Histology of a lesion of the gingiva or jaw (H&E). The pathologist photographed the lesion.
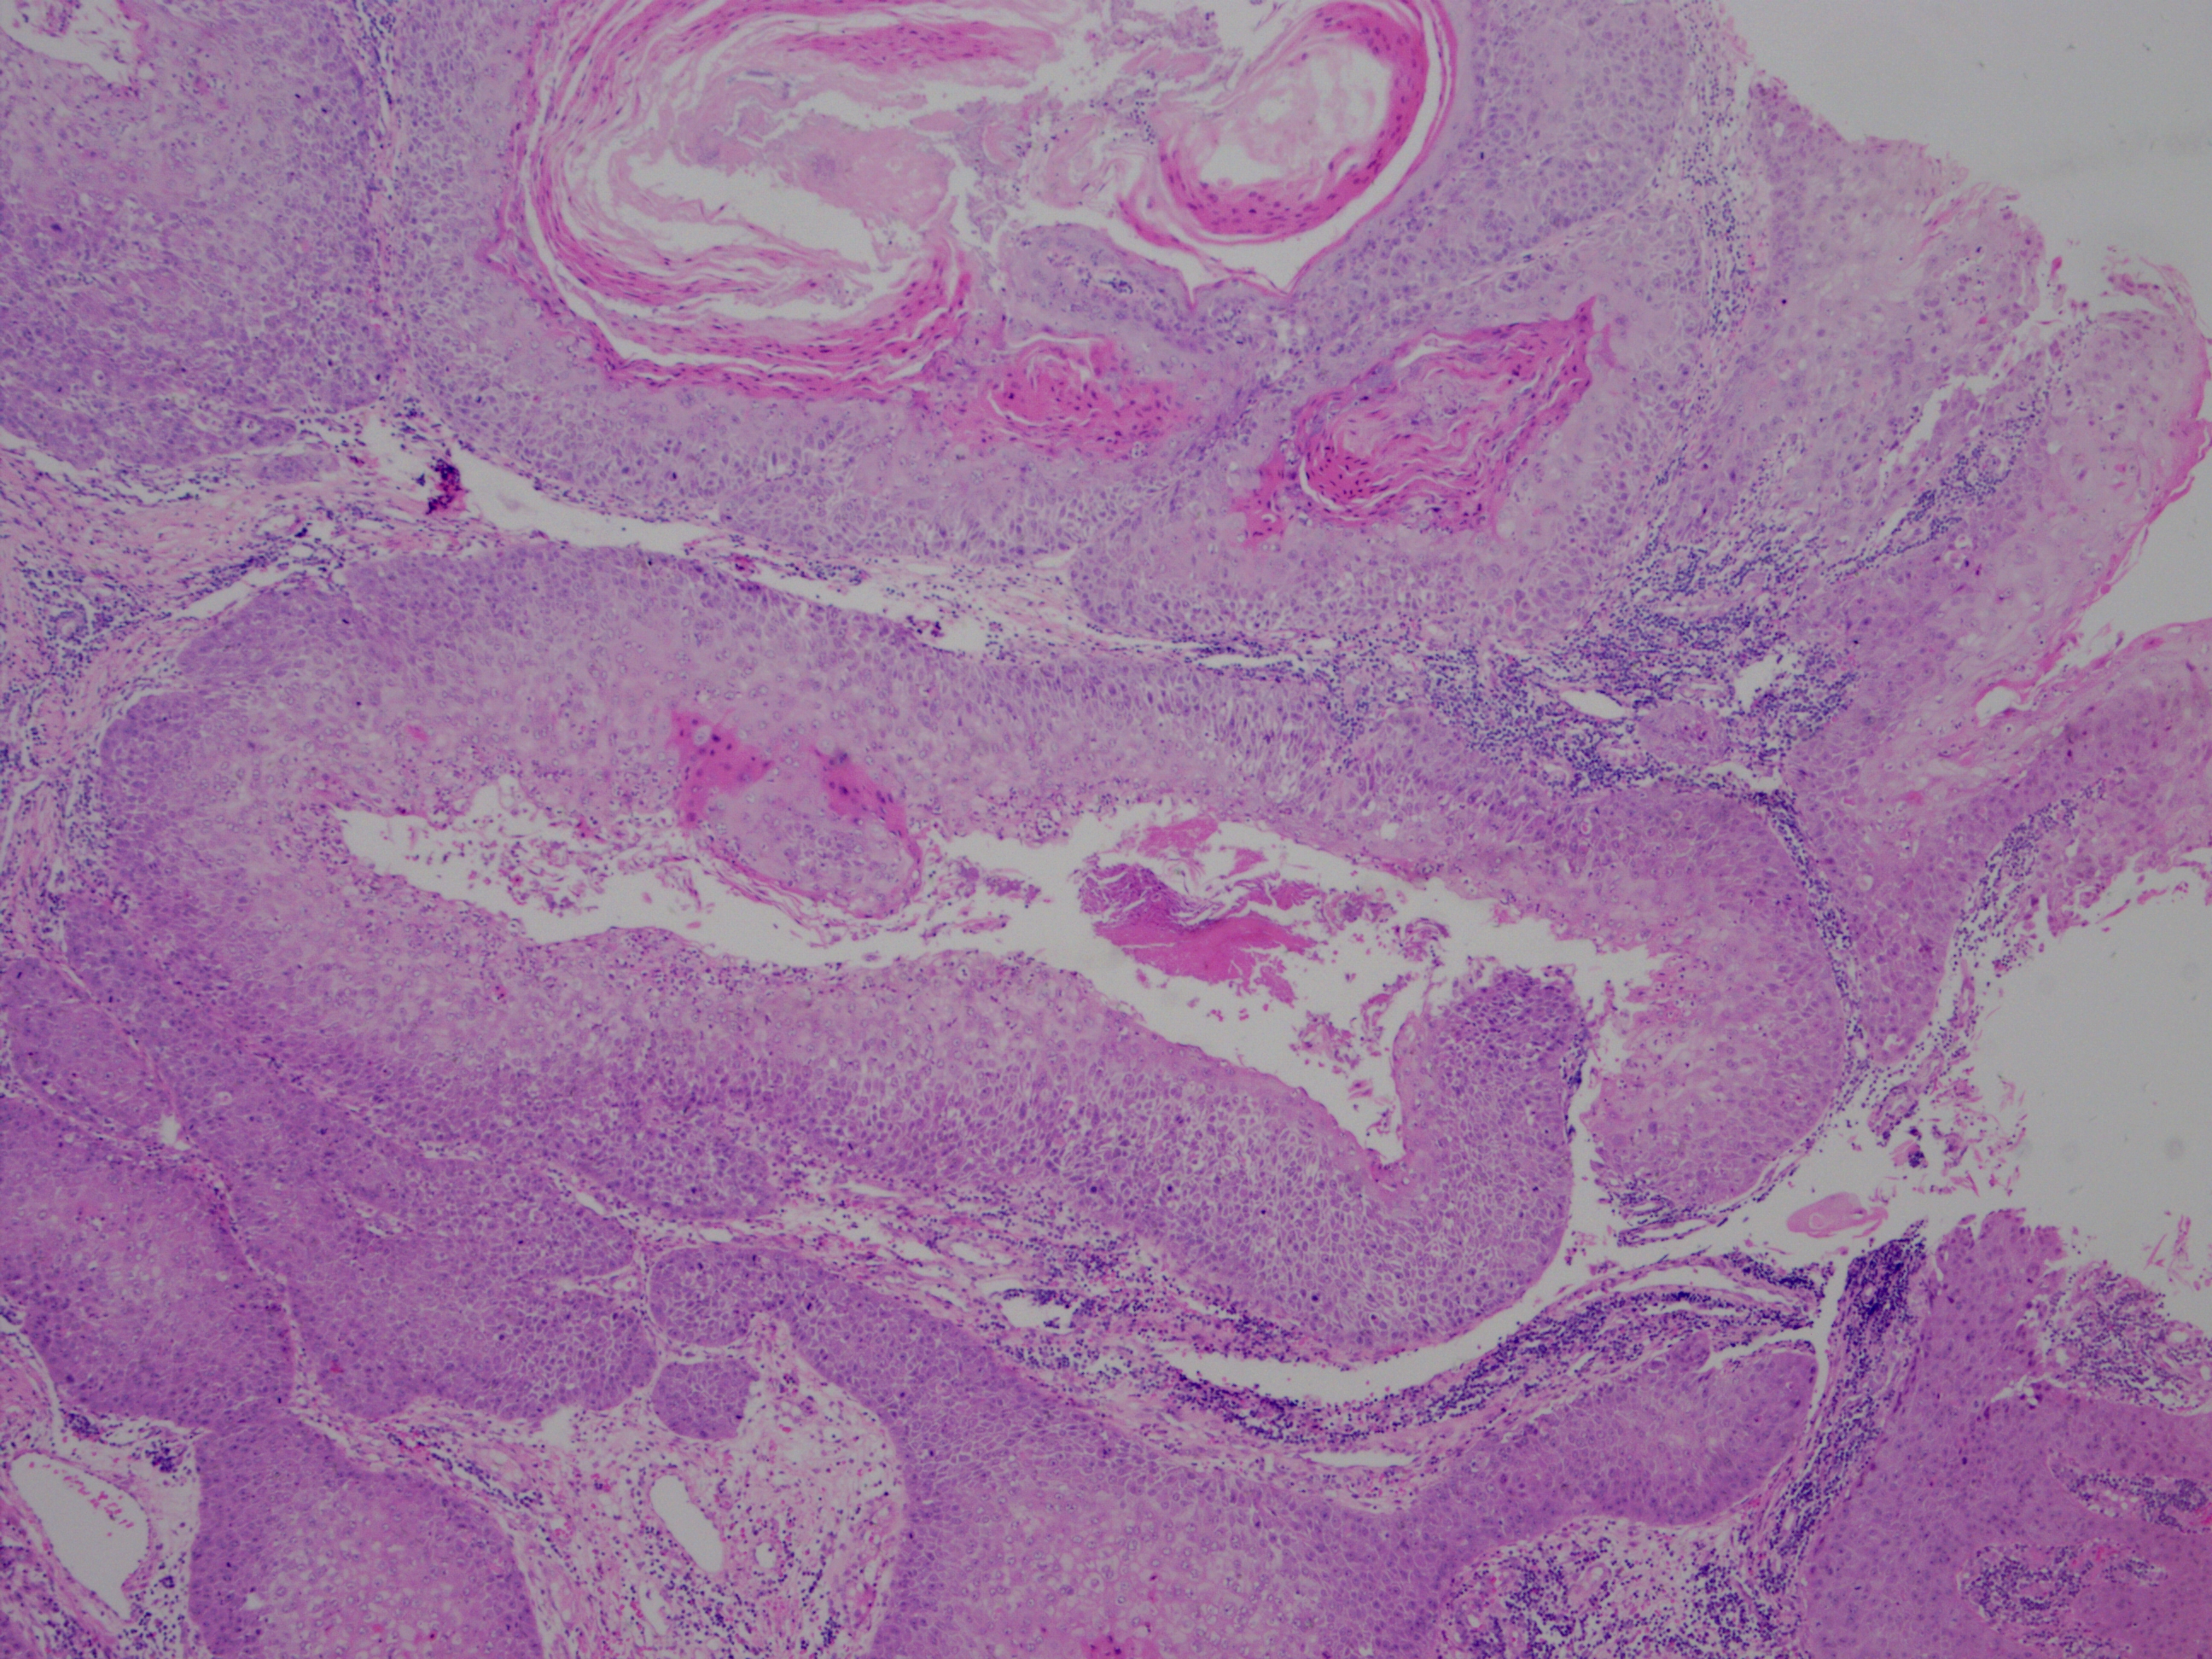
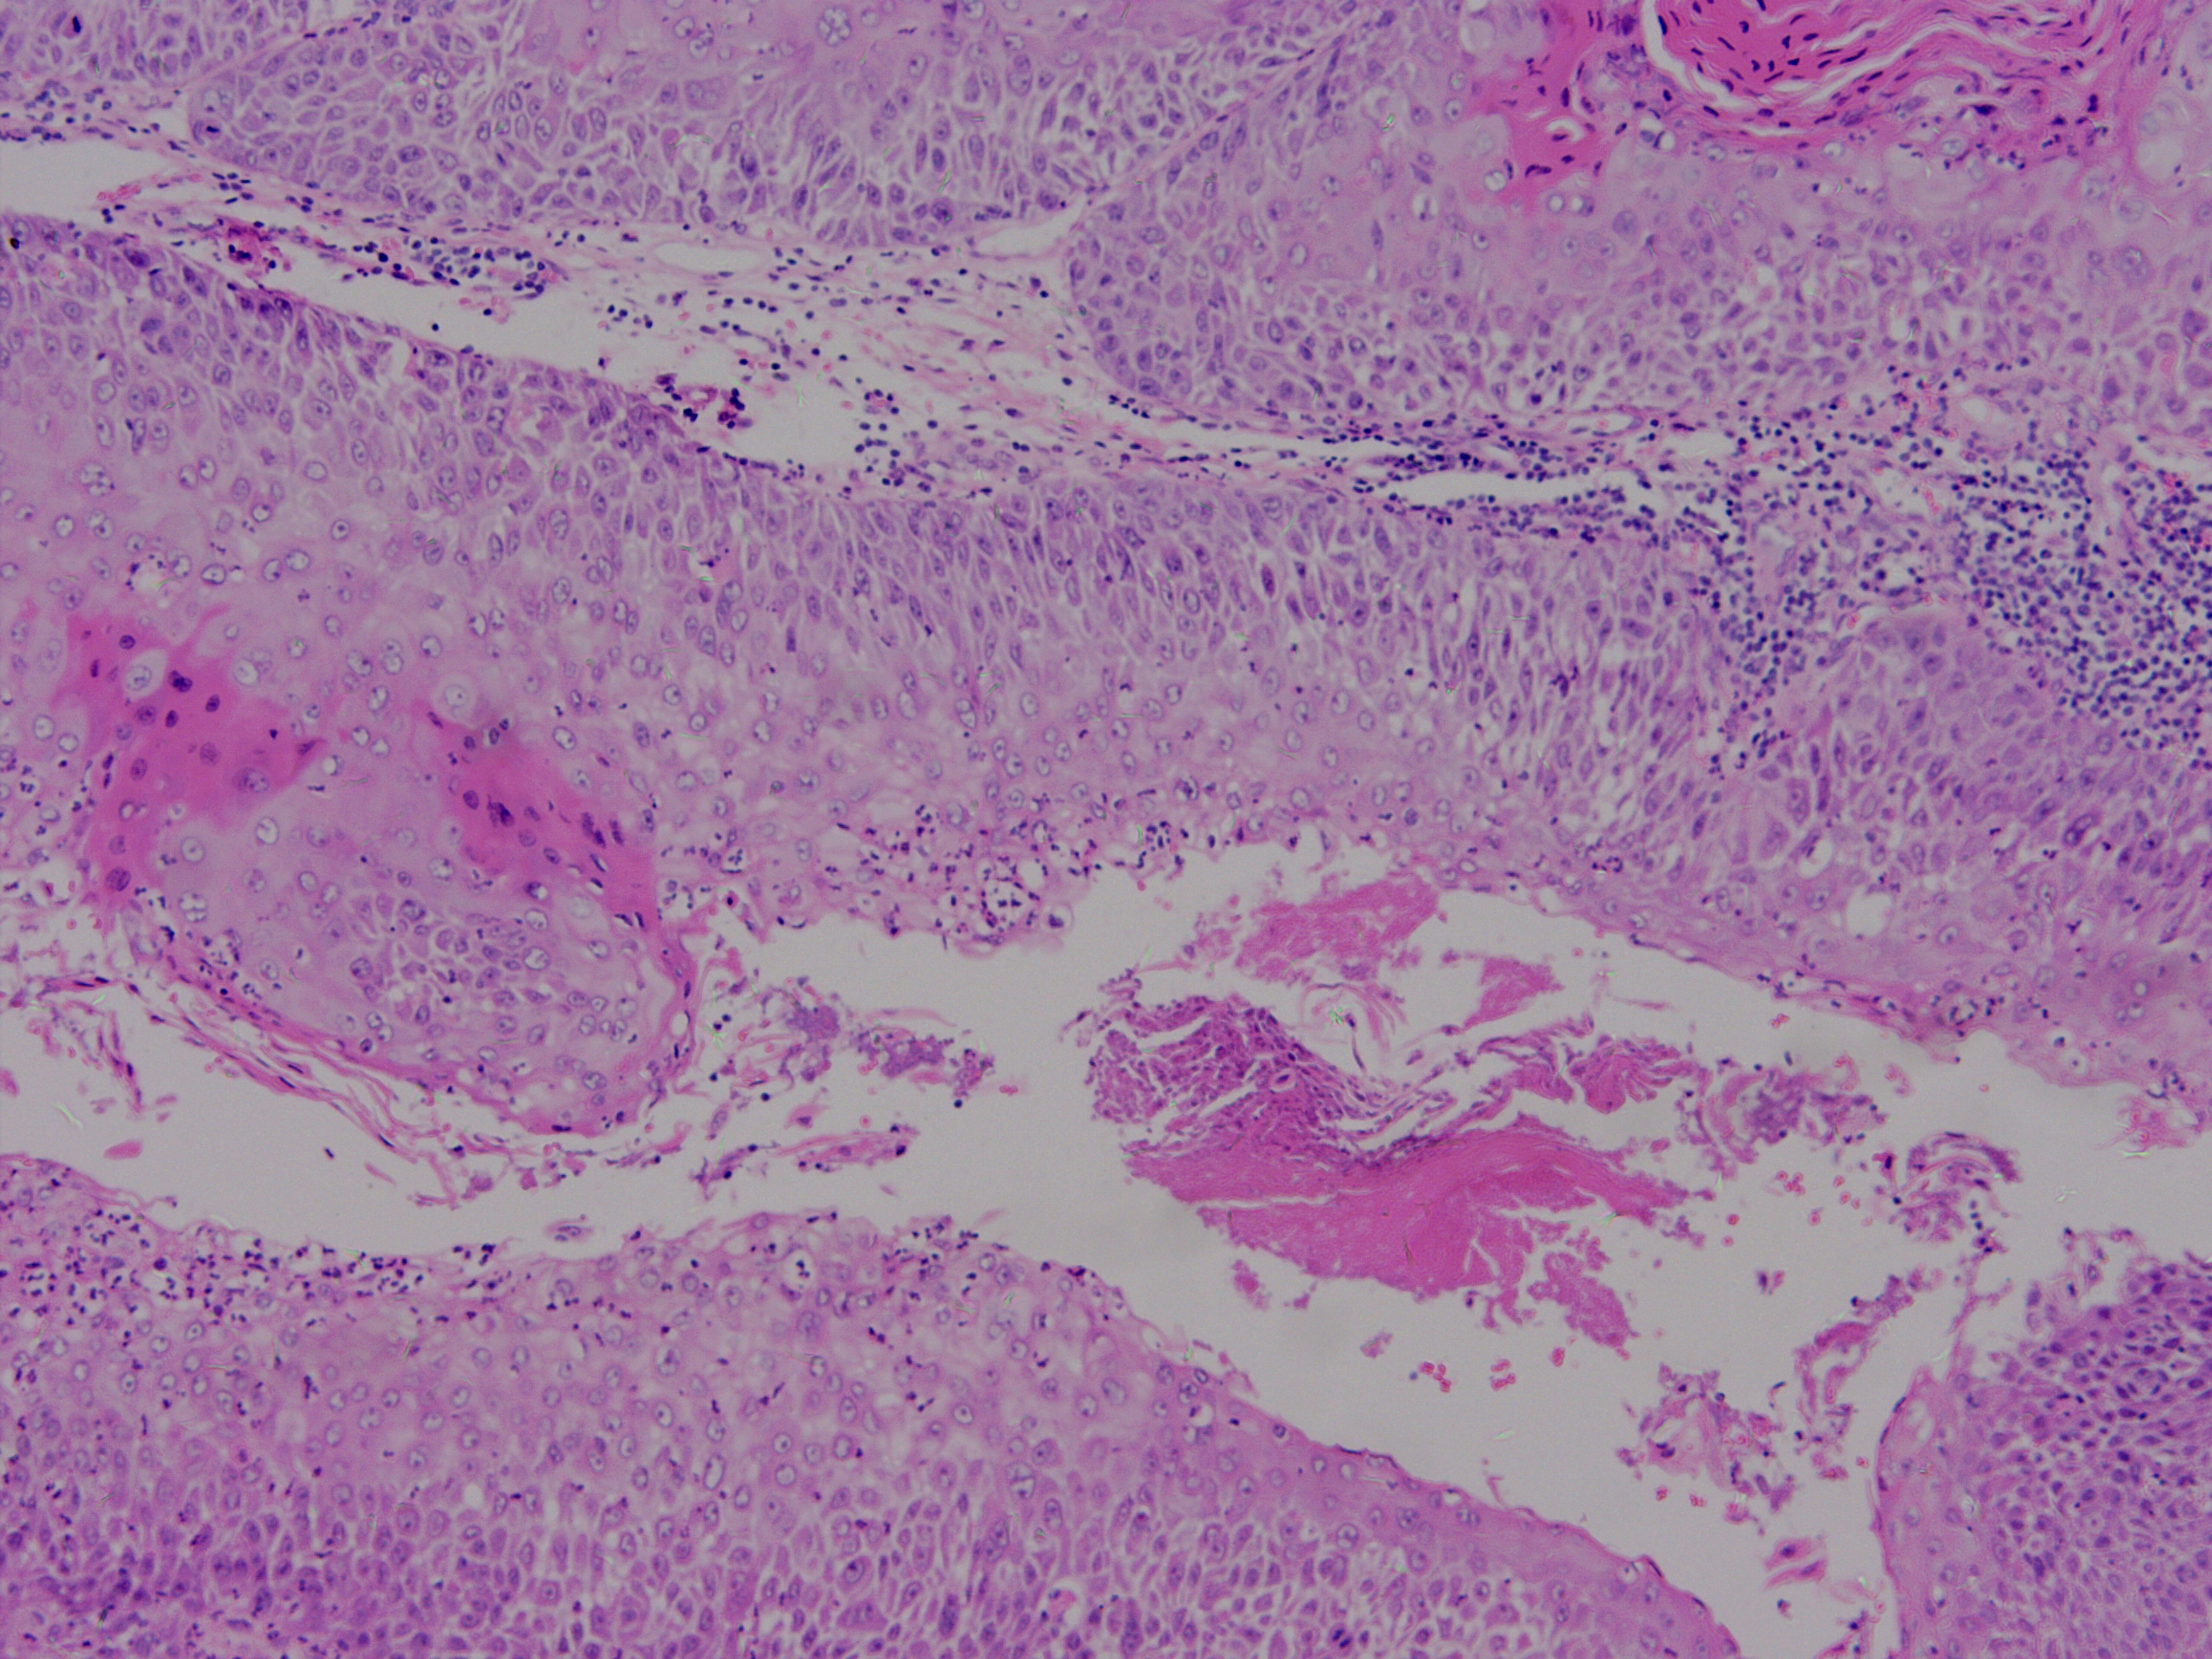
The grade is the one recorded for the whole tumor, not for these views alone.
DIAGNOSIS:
Well differentiated squamous cell carcinoma (G1).